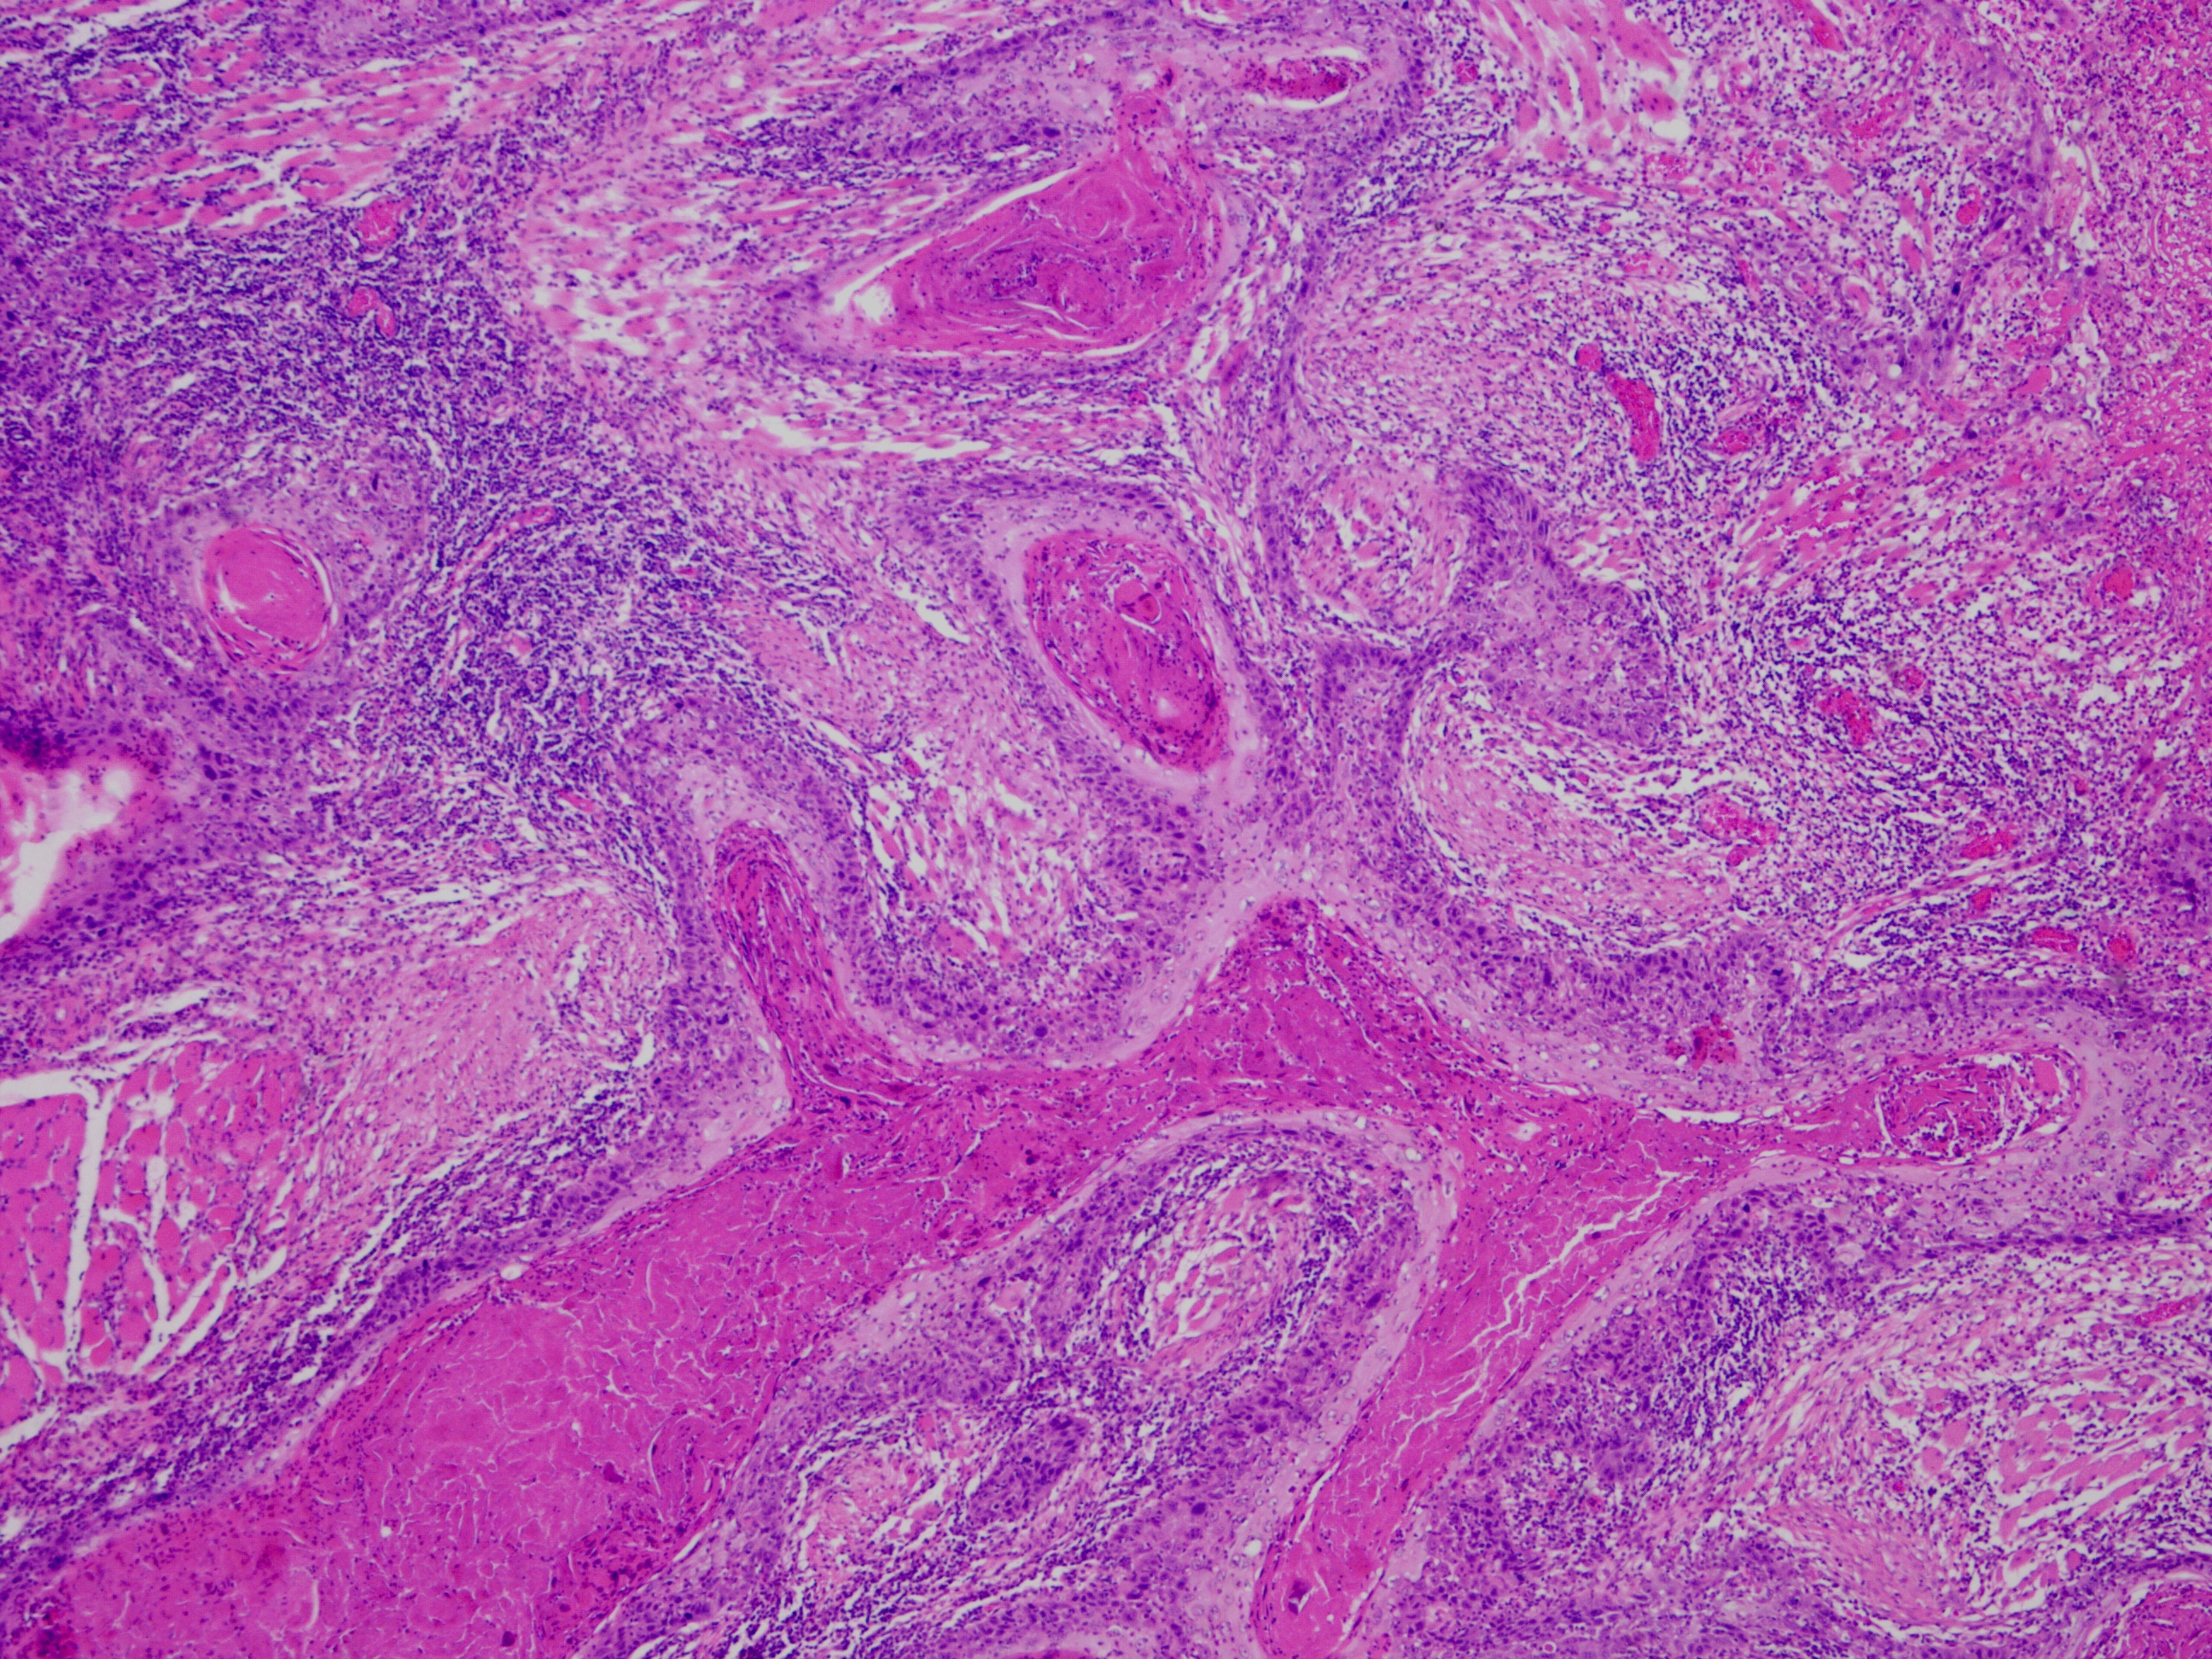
View 1: ×40.
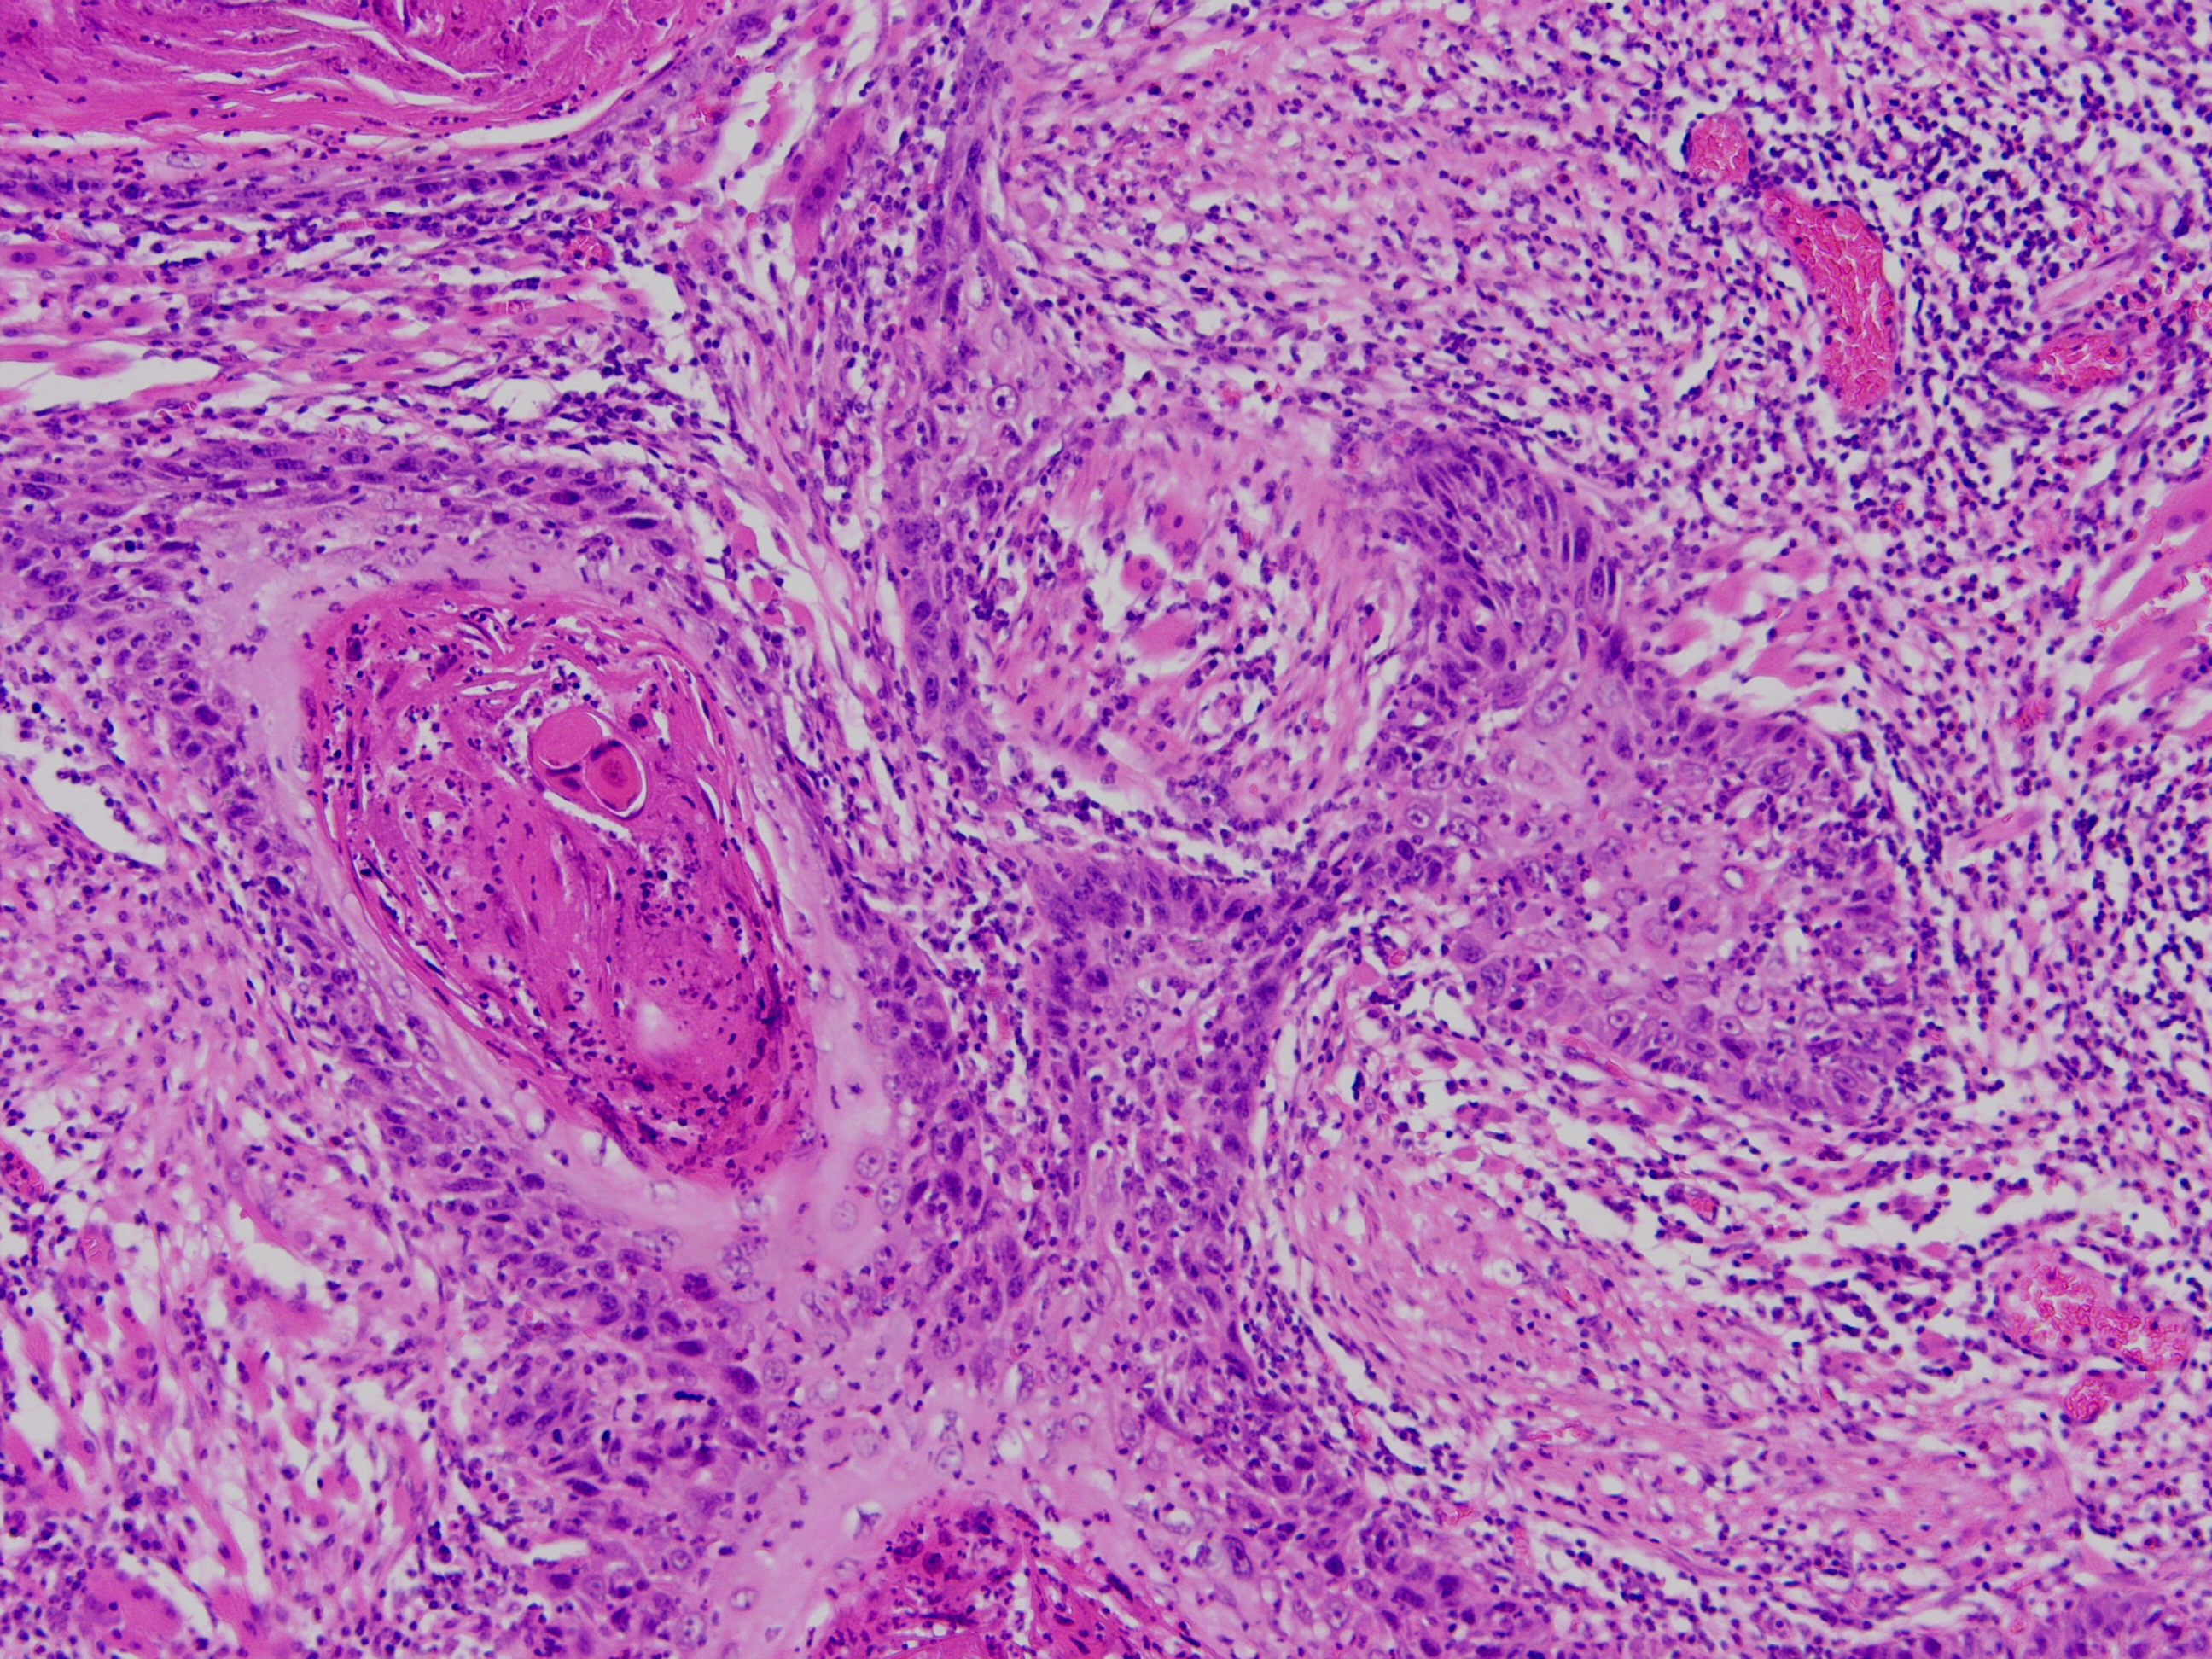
View 2: ×100.
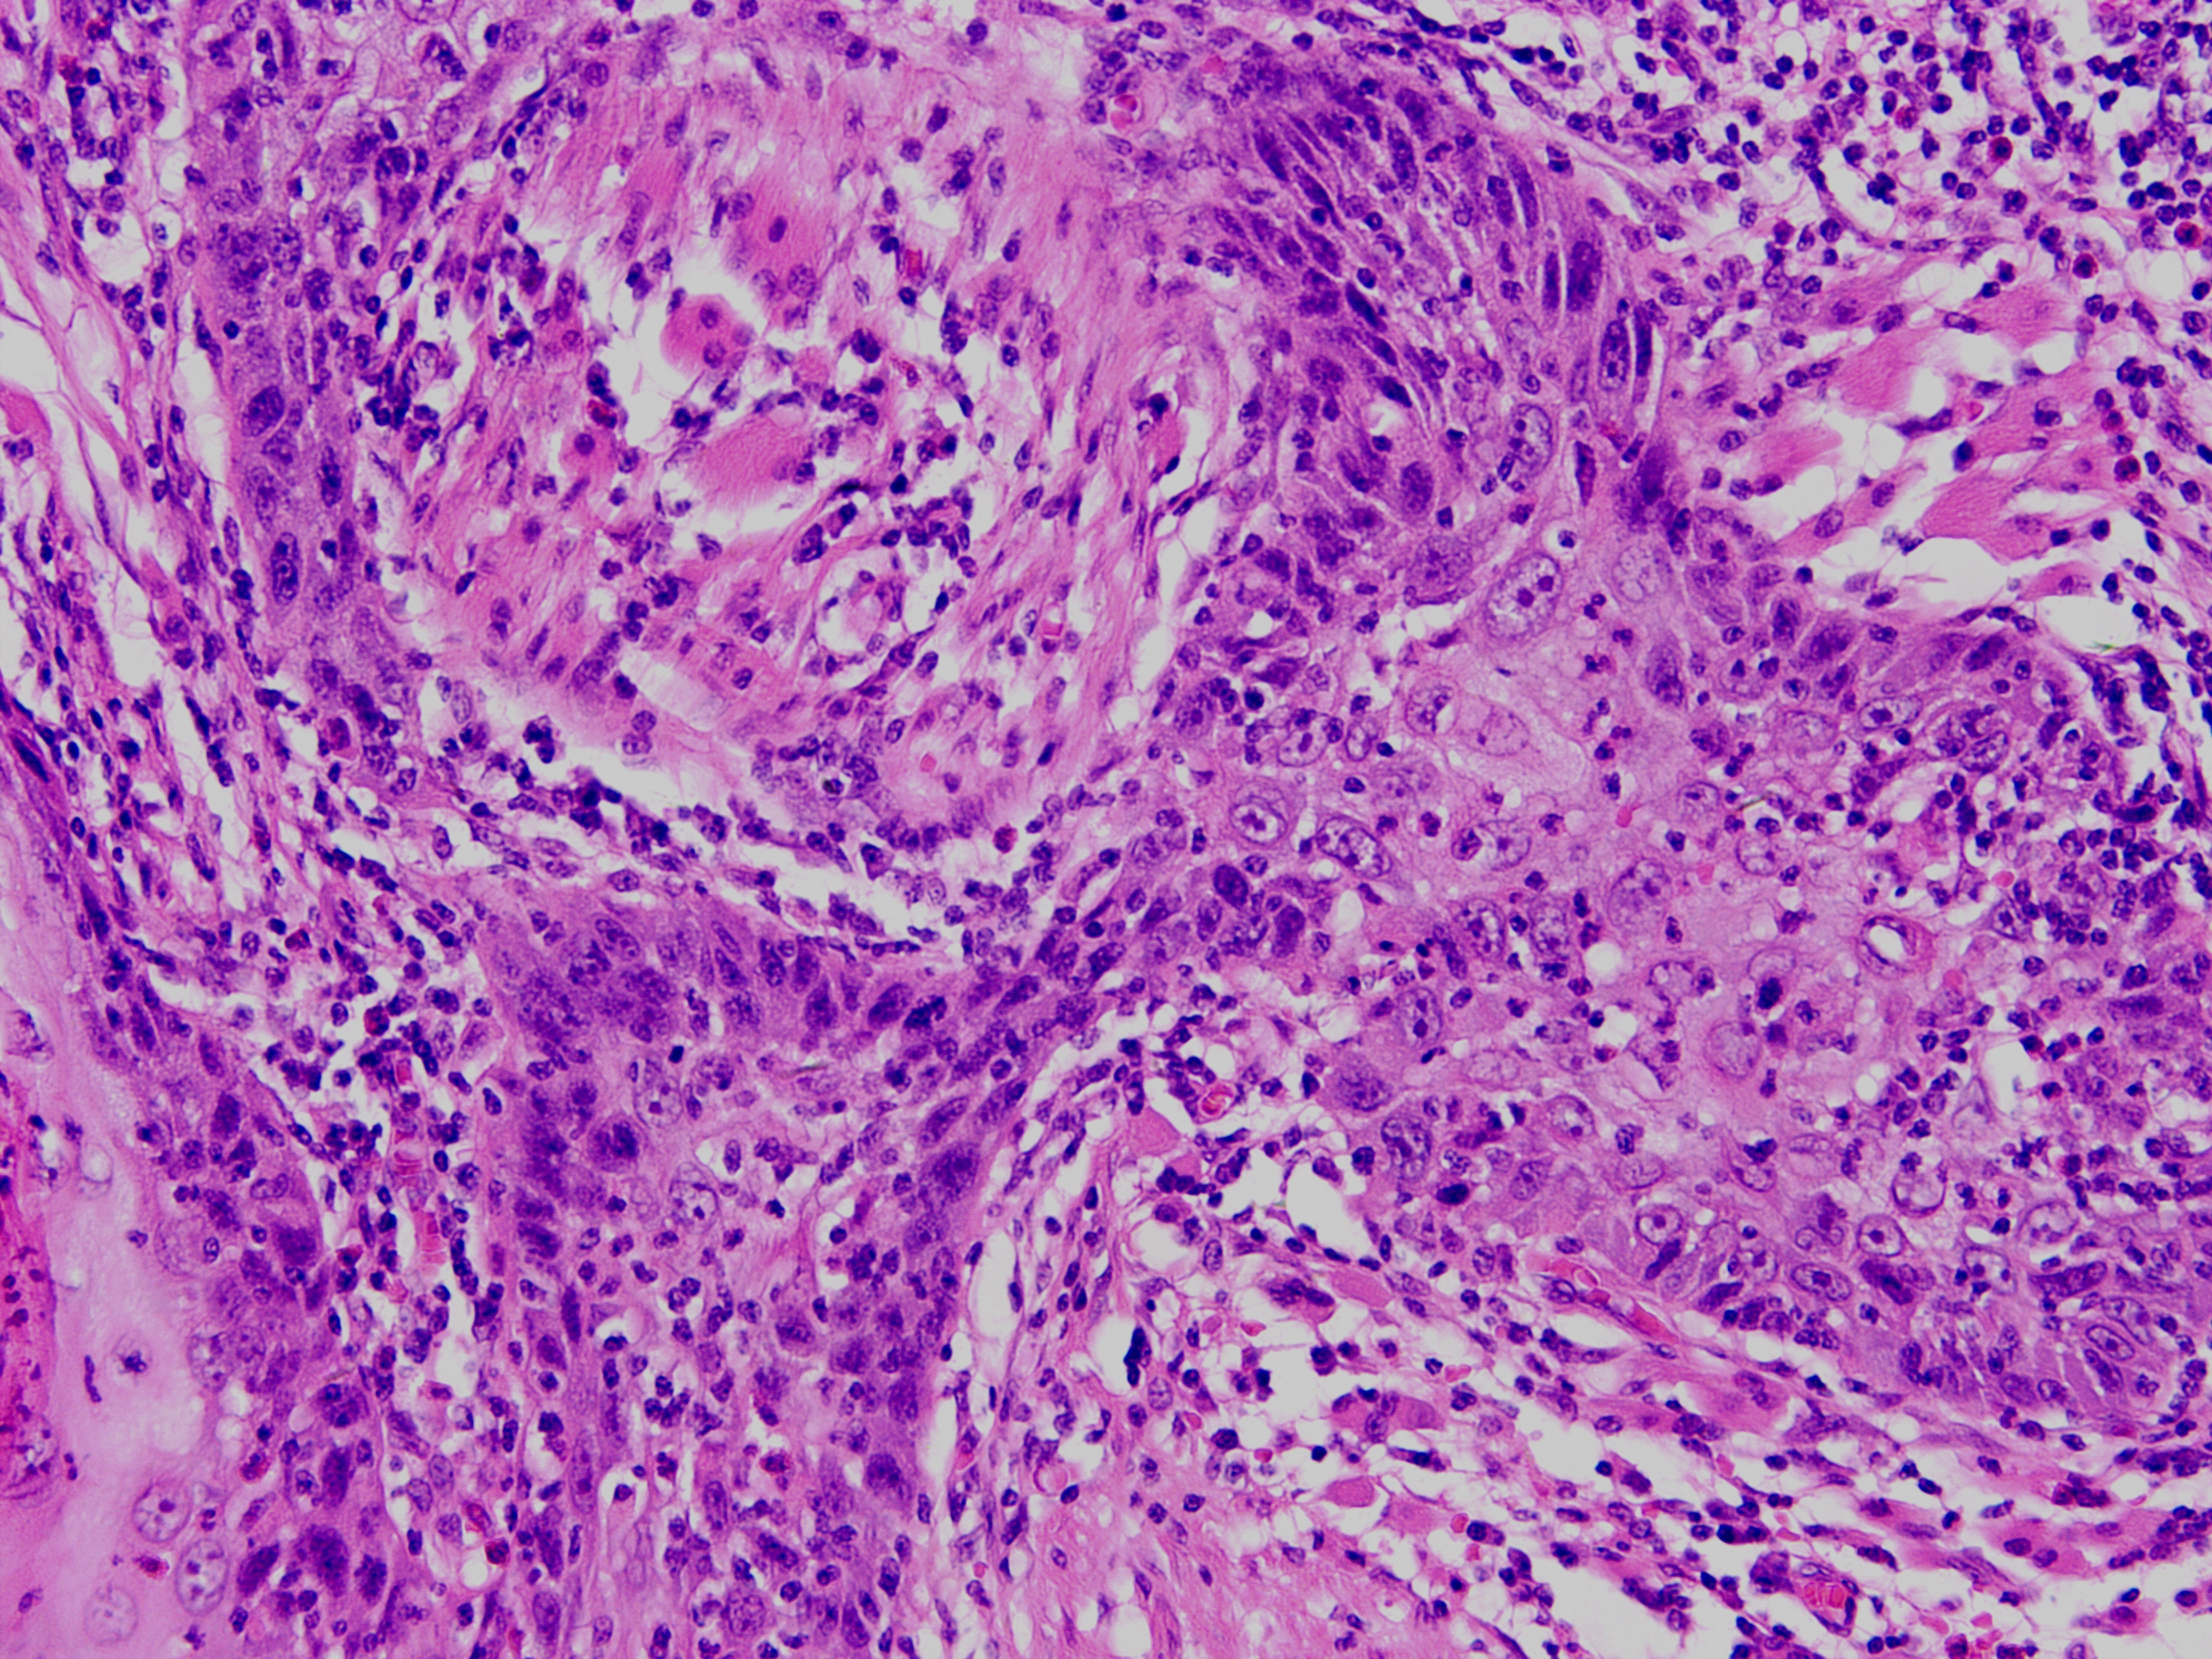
View 3: ×200.
Formalin-fixed, paraffin-embedded tissue from the tongue, stained with H&E; three microscope photos from the central part of the tumor.
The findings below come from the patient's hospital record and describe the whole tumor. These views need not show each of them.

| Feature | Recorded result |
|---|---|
| Diagnosis | squamous cell carcinoma |
| Differentiation | moderately differentiated |
| Vascular invasion | not noted |
| Perineural invasion (PNI) | not noted |
| Lymph node metastasis | not noted |
| Surgical margin | clear of tumor |